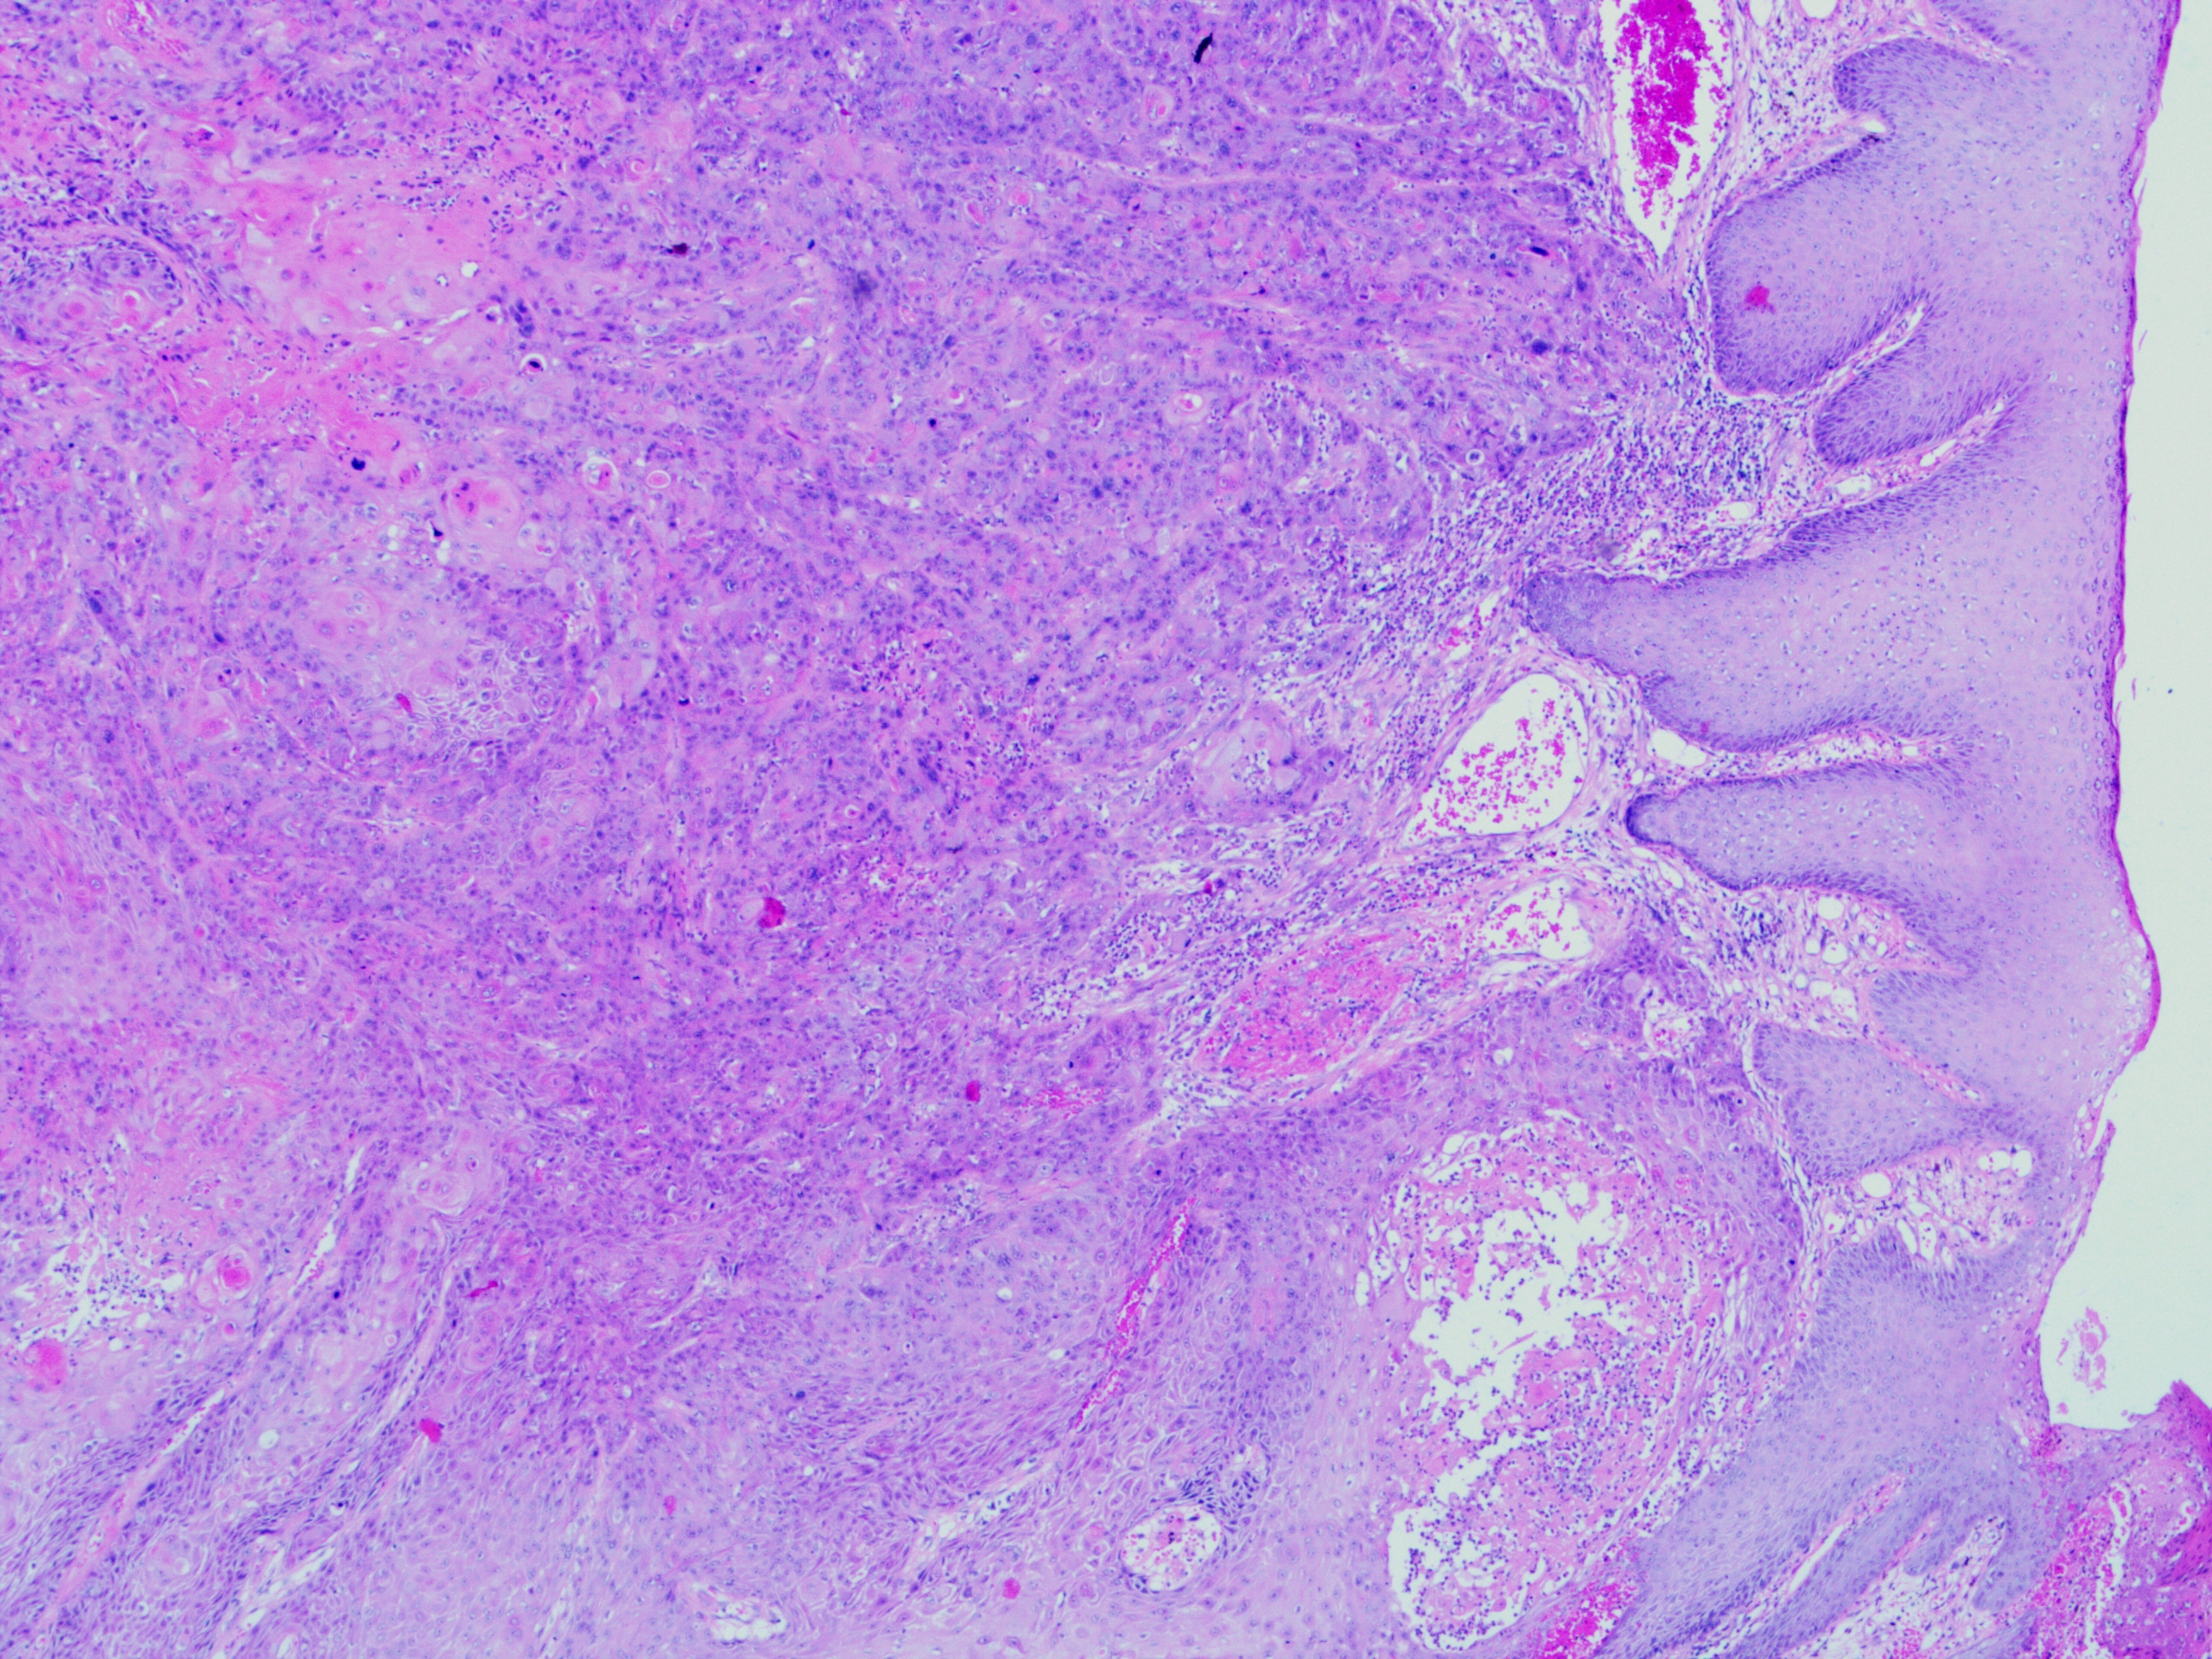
Above: 4x objective.
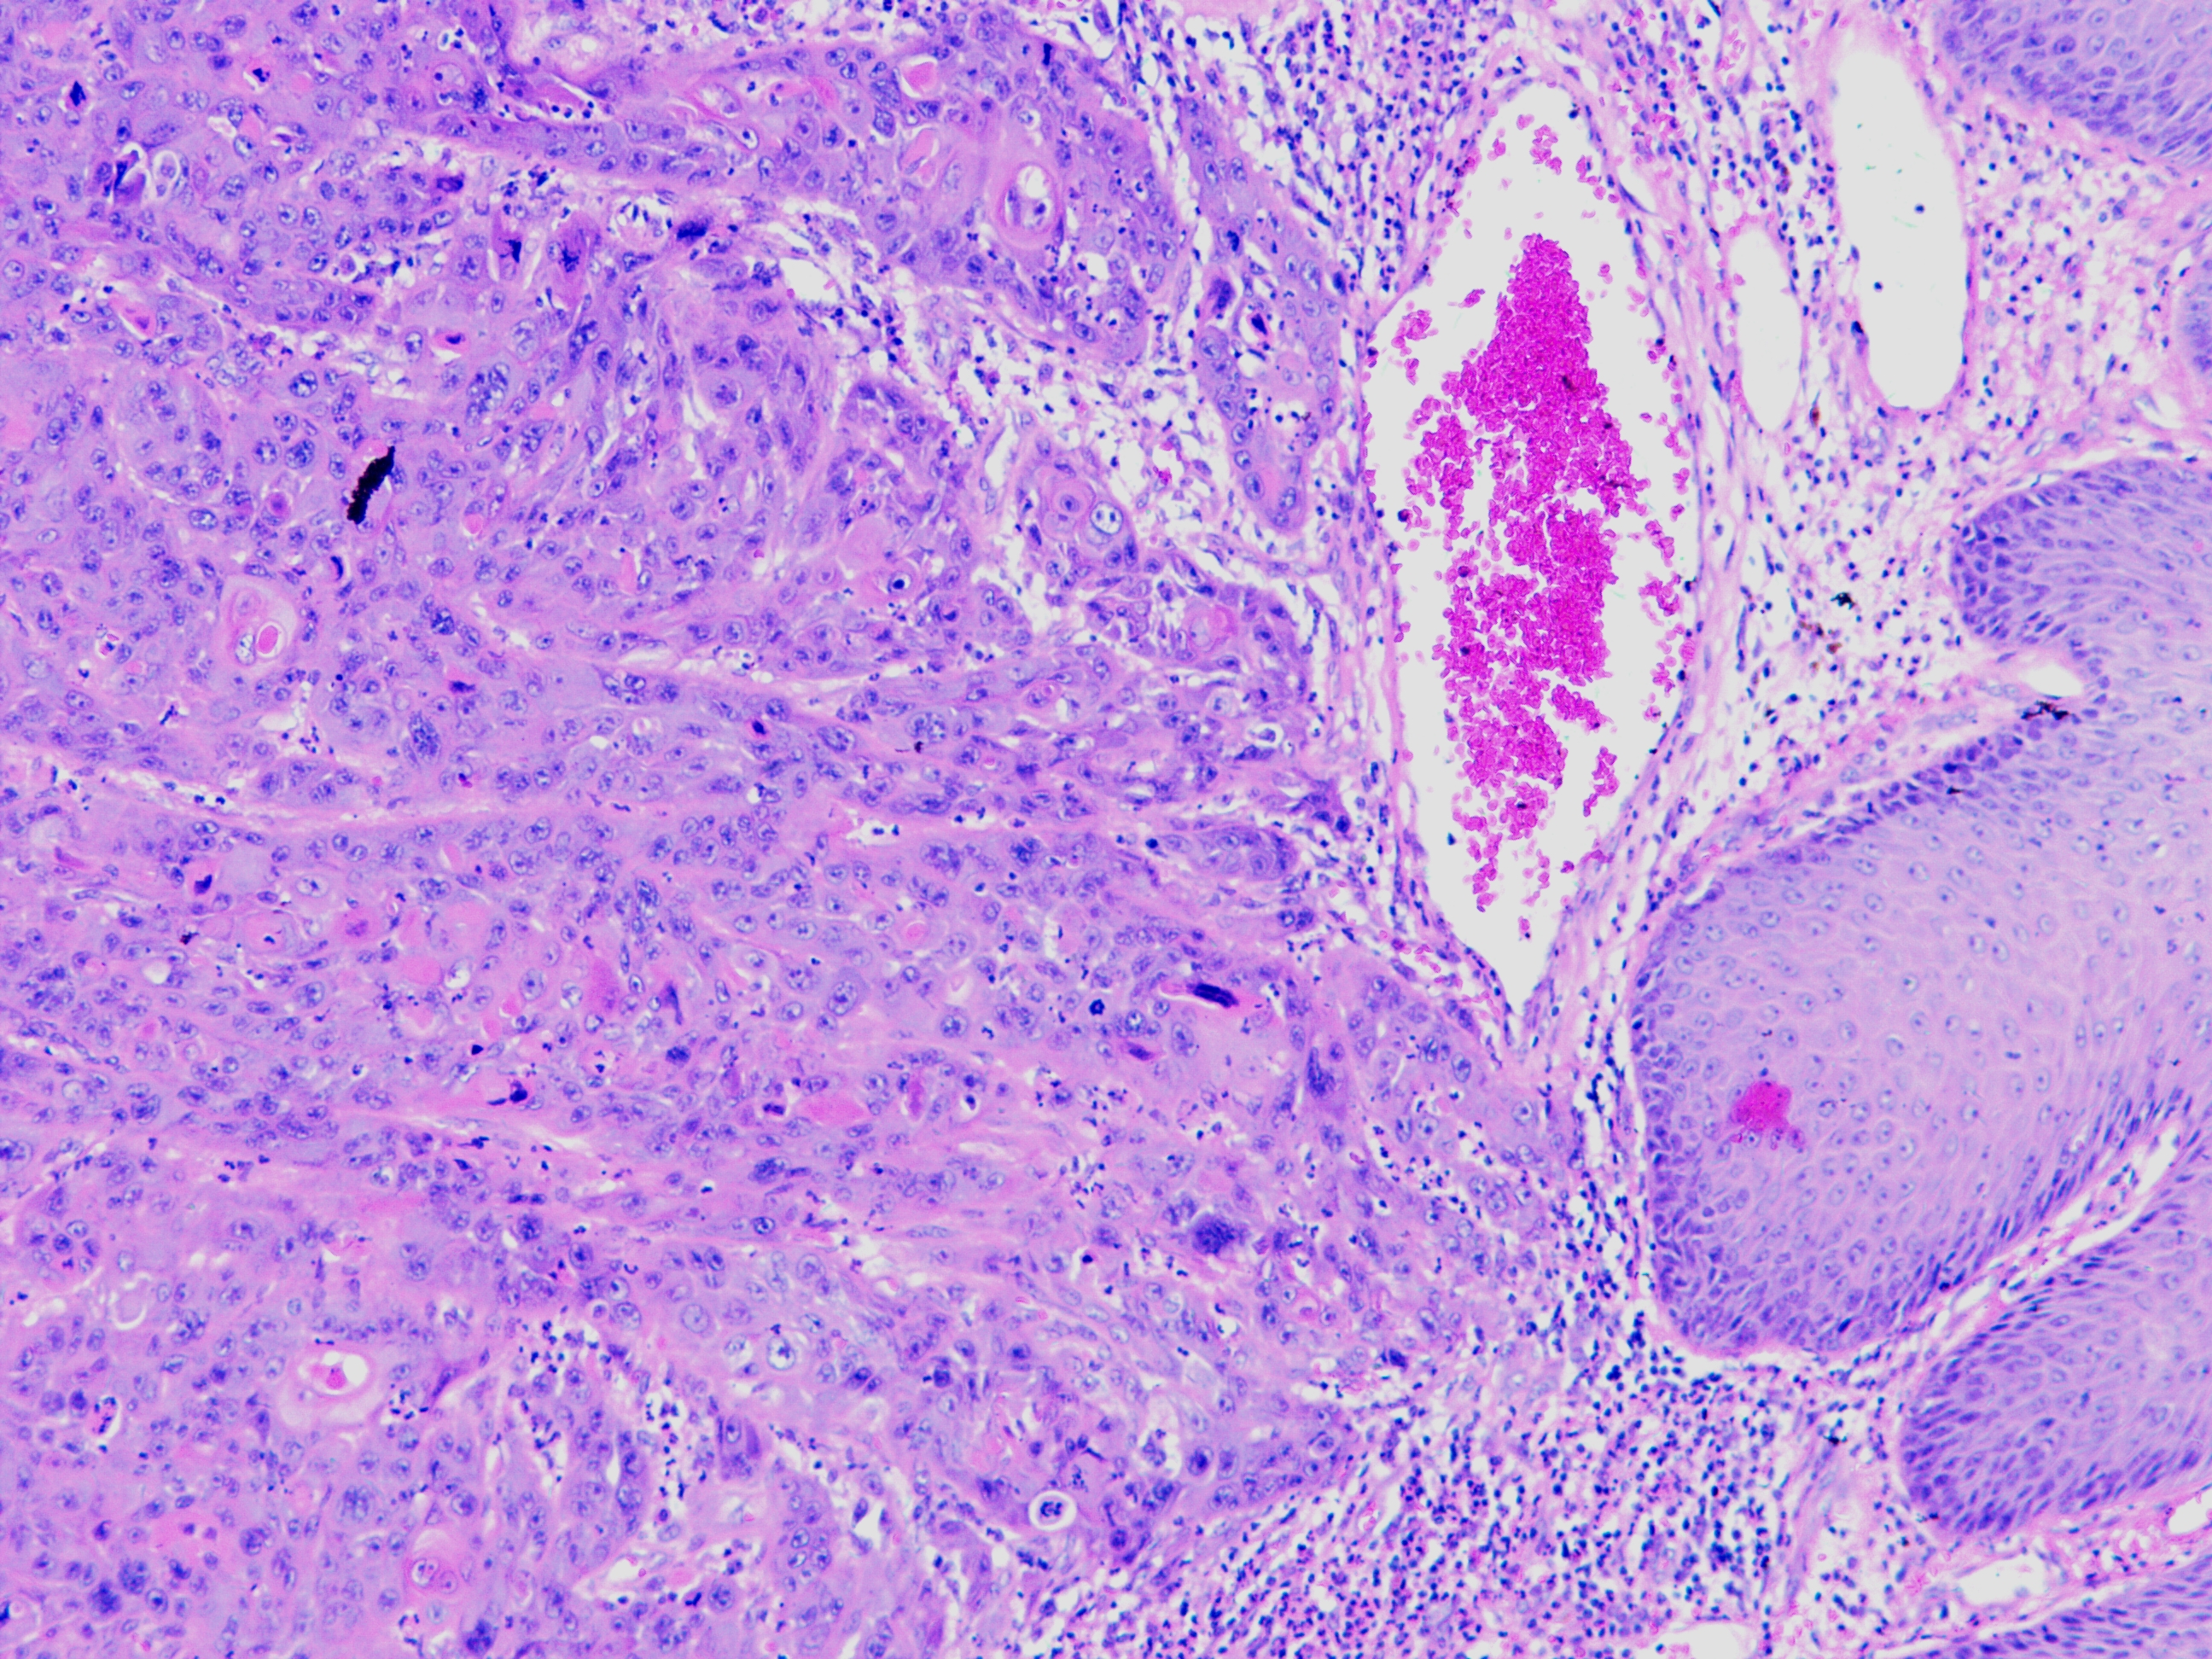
Above: 10x objective.
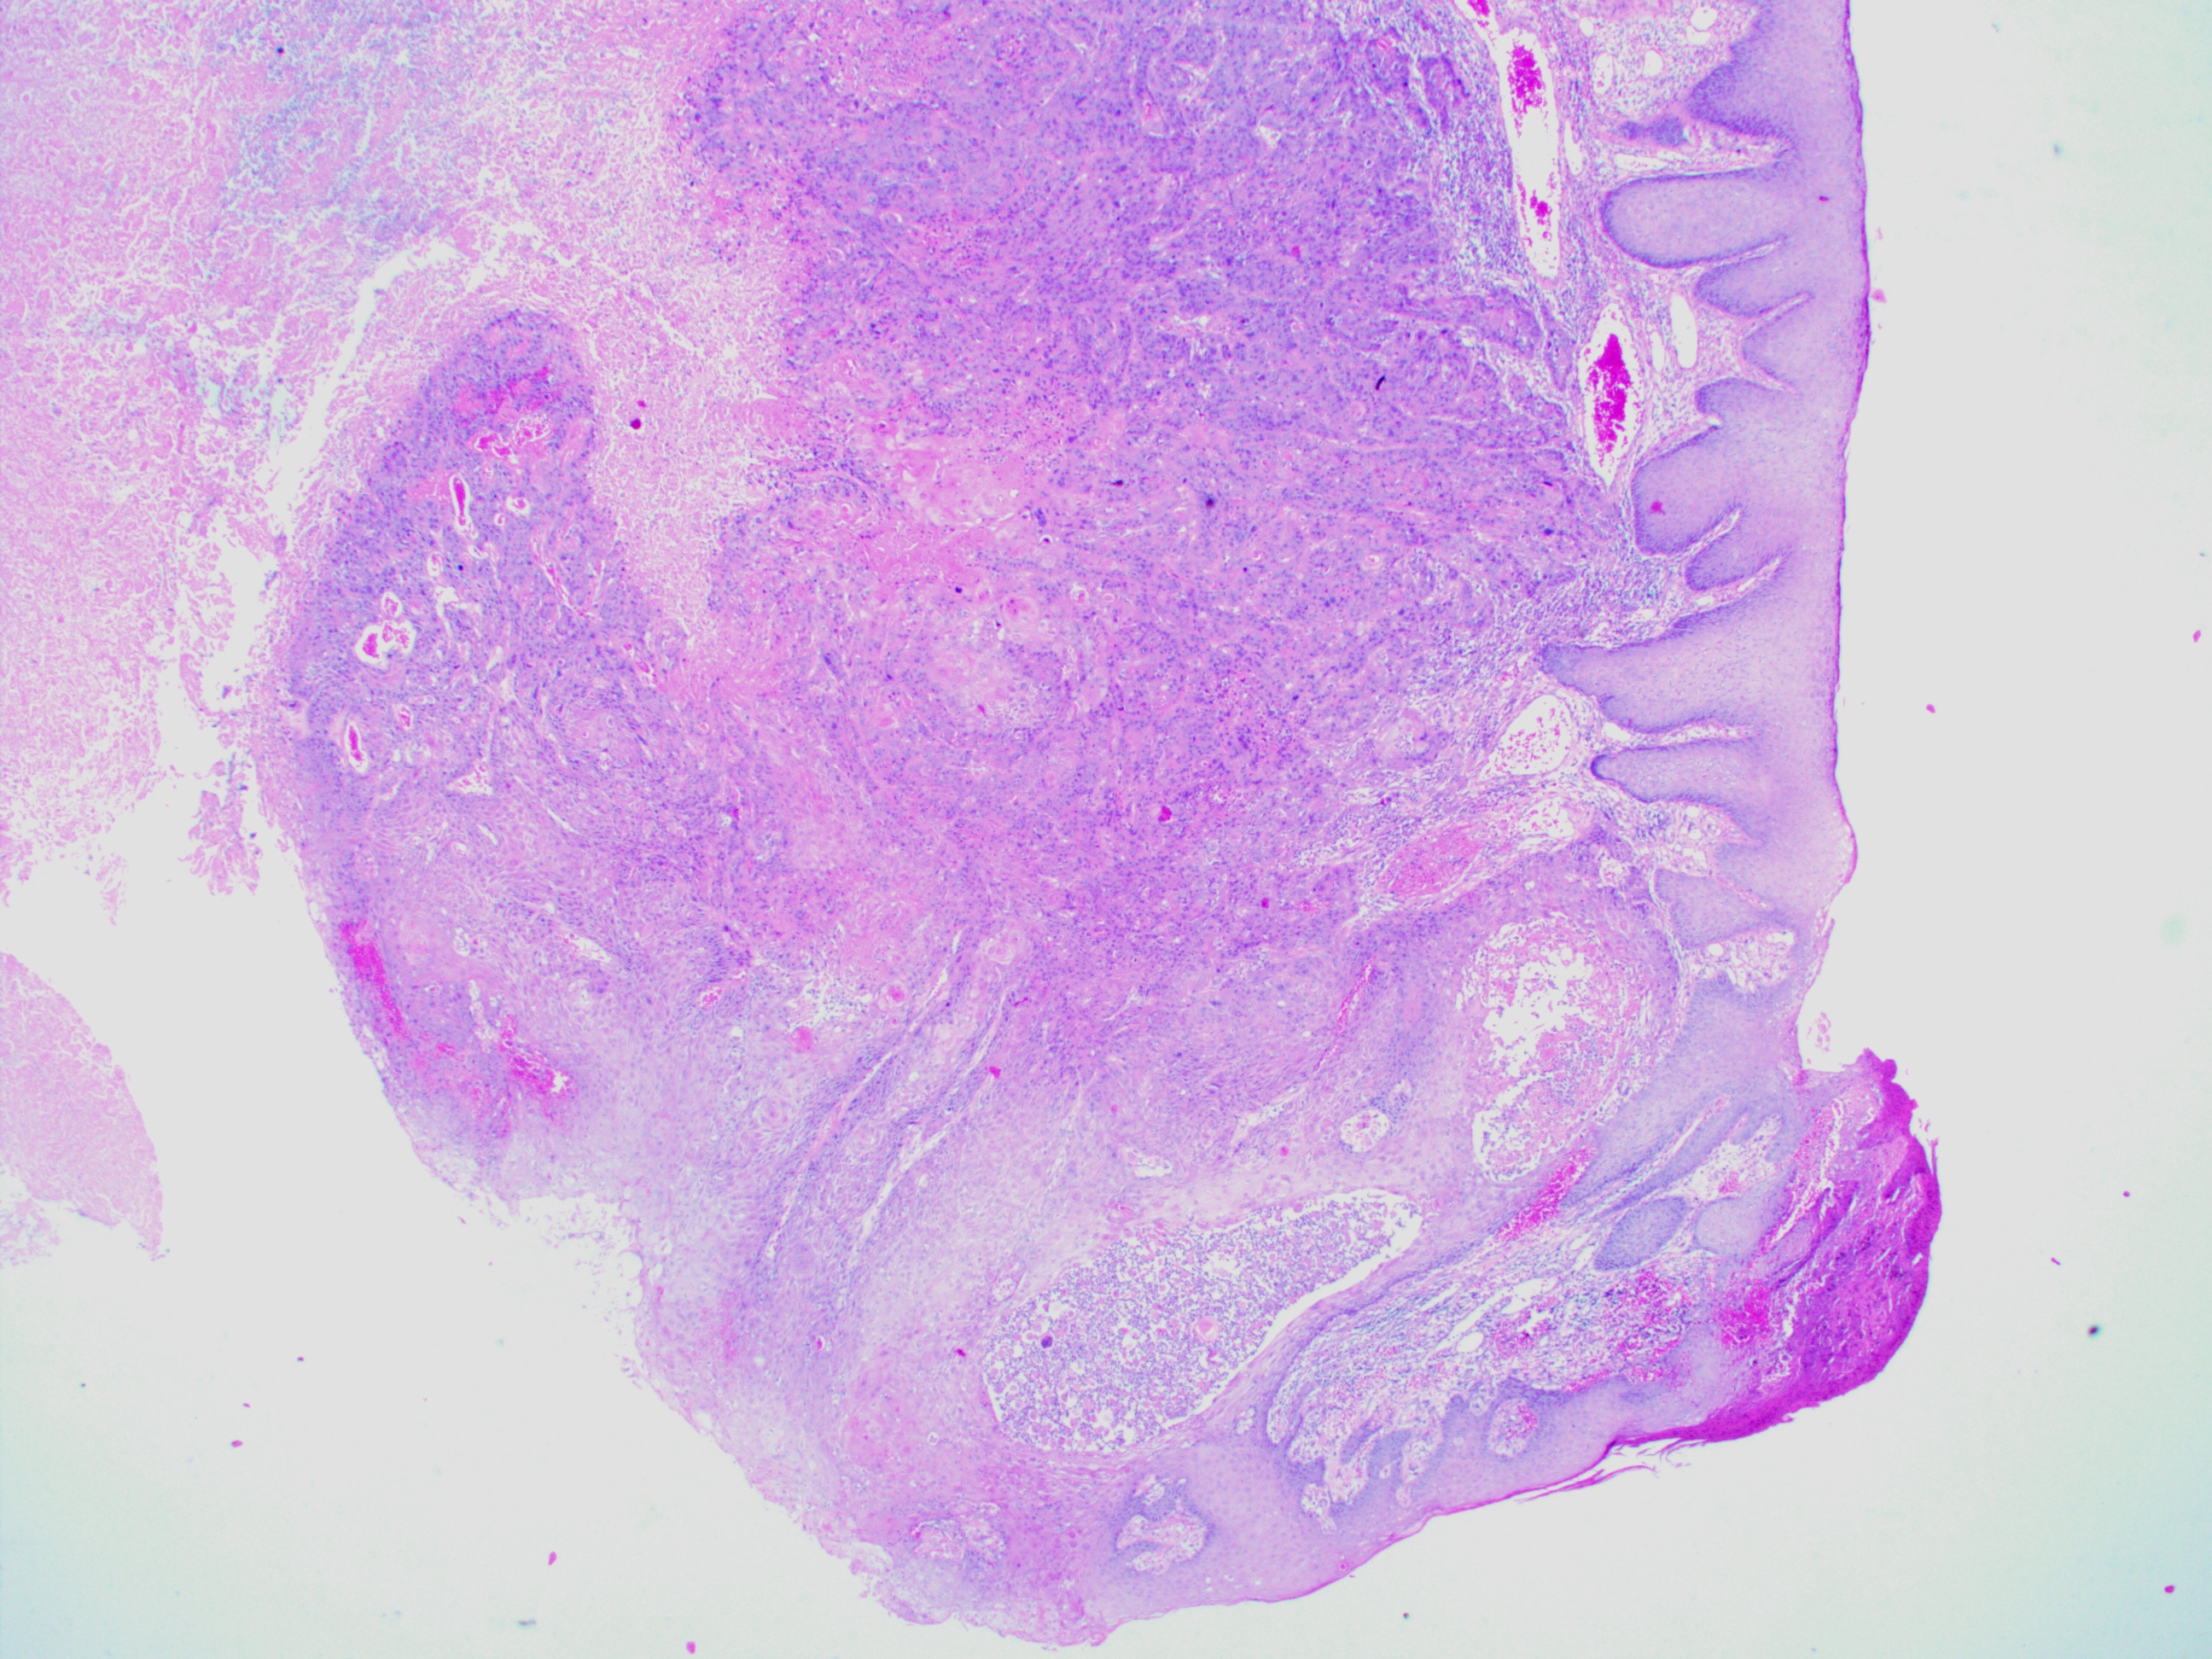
Above: 2x objective.
Paraffin section from the gingiva or jaw, H&E: three views of one area from the tumor.
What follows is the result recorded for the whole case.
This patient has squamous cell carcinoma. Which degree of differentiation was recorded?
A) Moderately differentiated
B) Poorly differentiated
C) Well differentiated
Answer: A) Moderately differentiated.